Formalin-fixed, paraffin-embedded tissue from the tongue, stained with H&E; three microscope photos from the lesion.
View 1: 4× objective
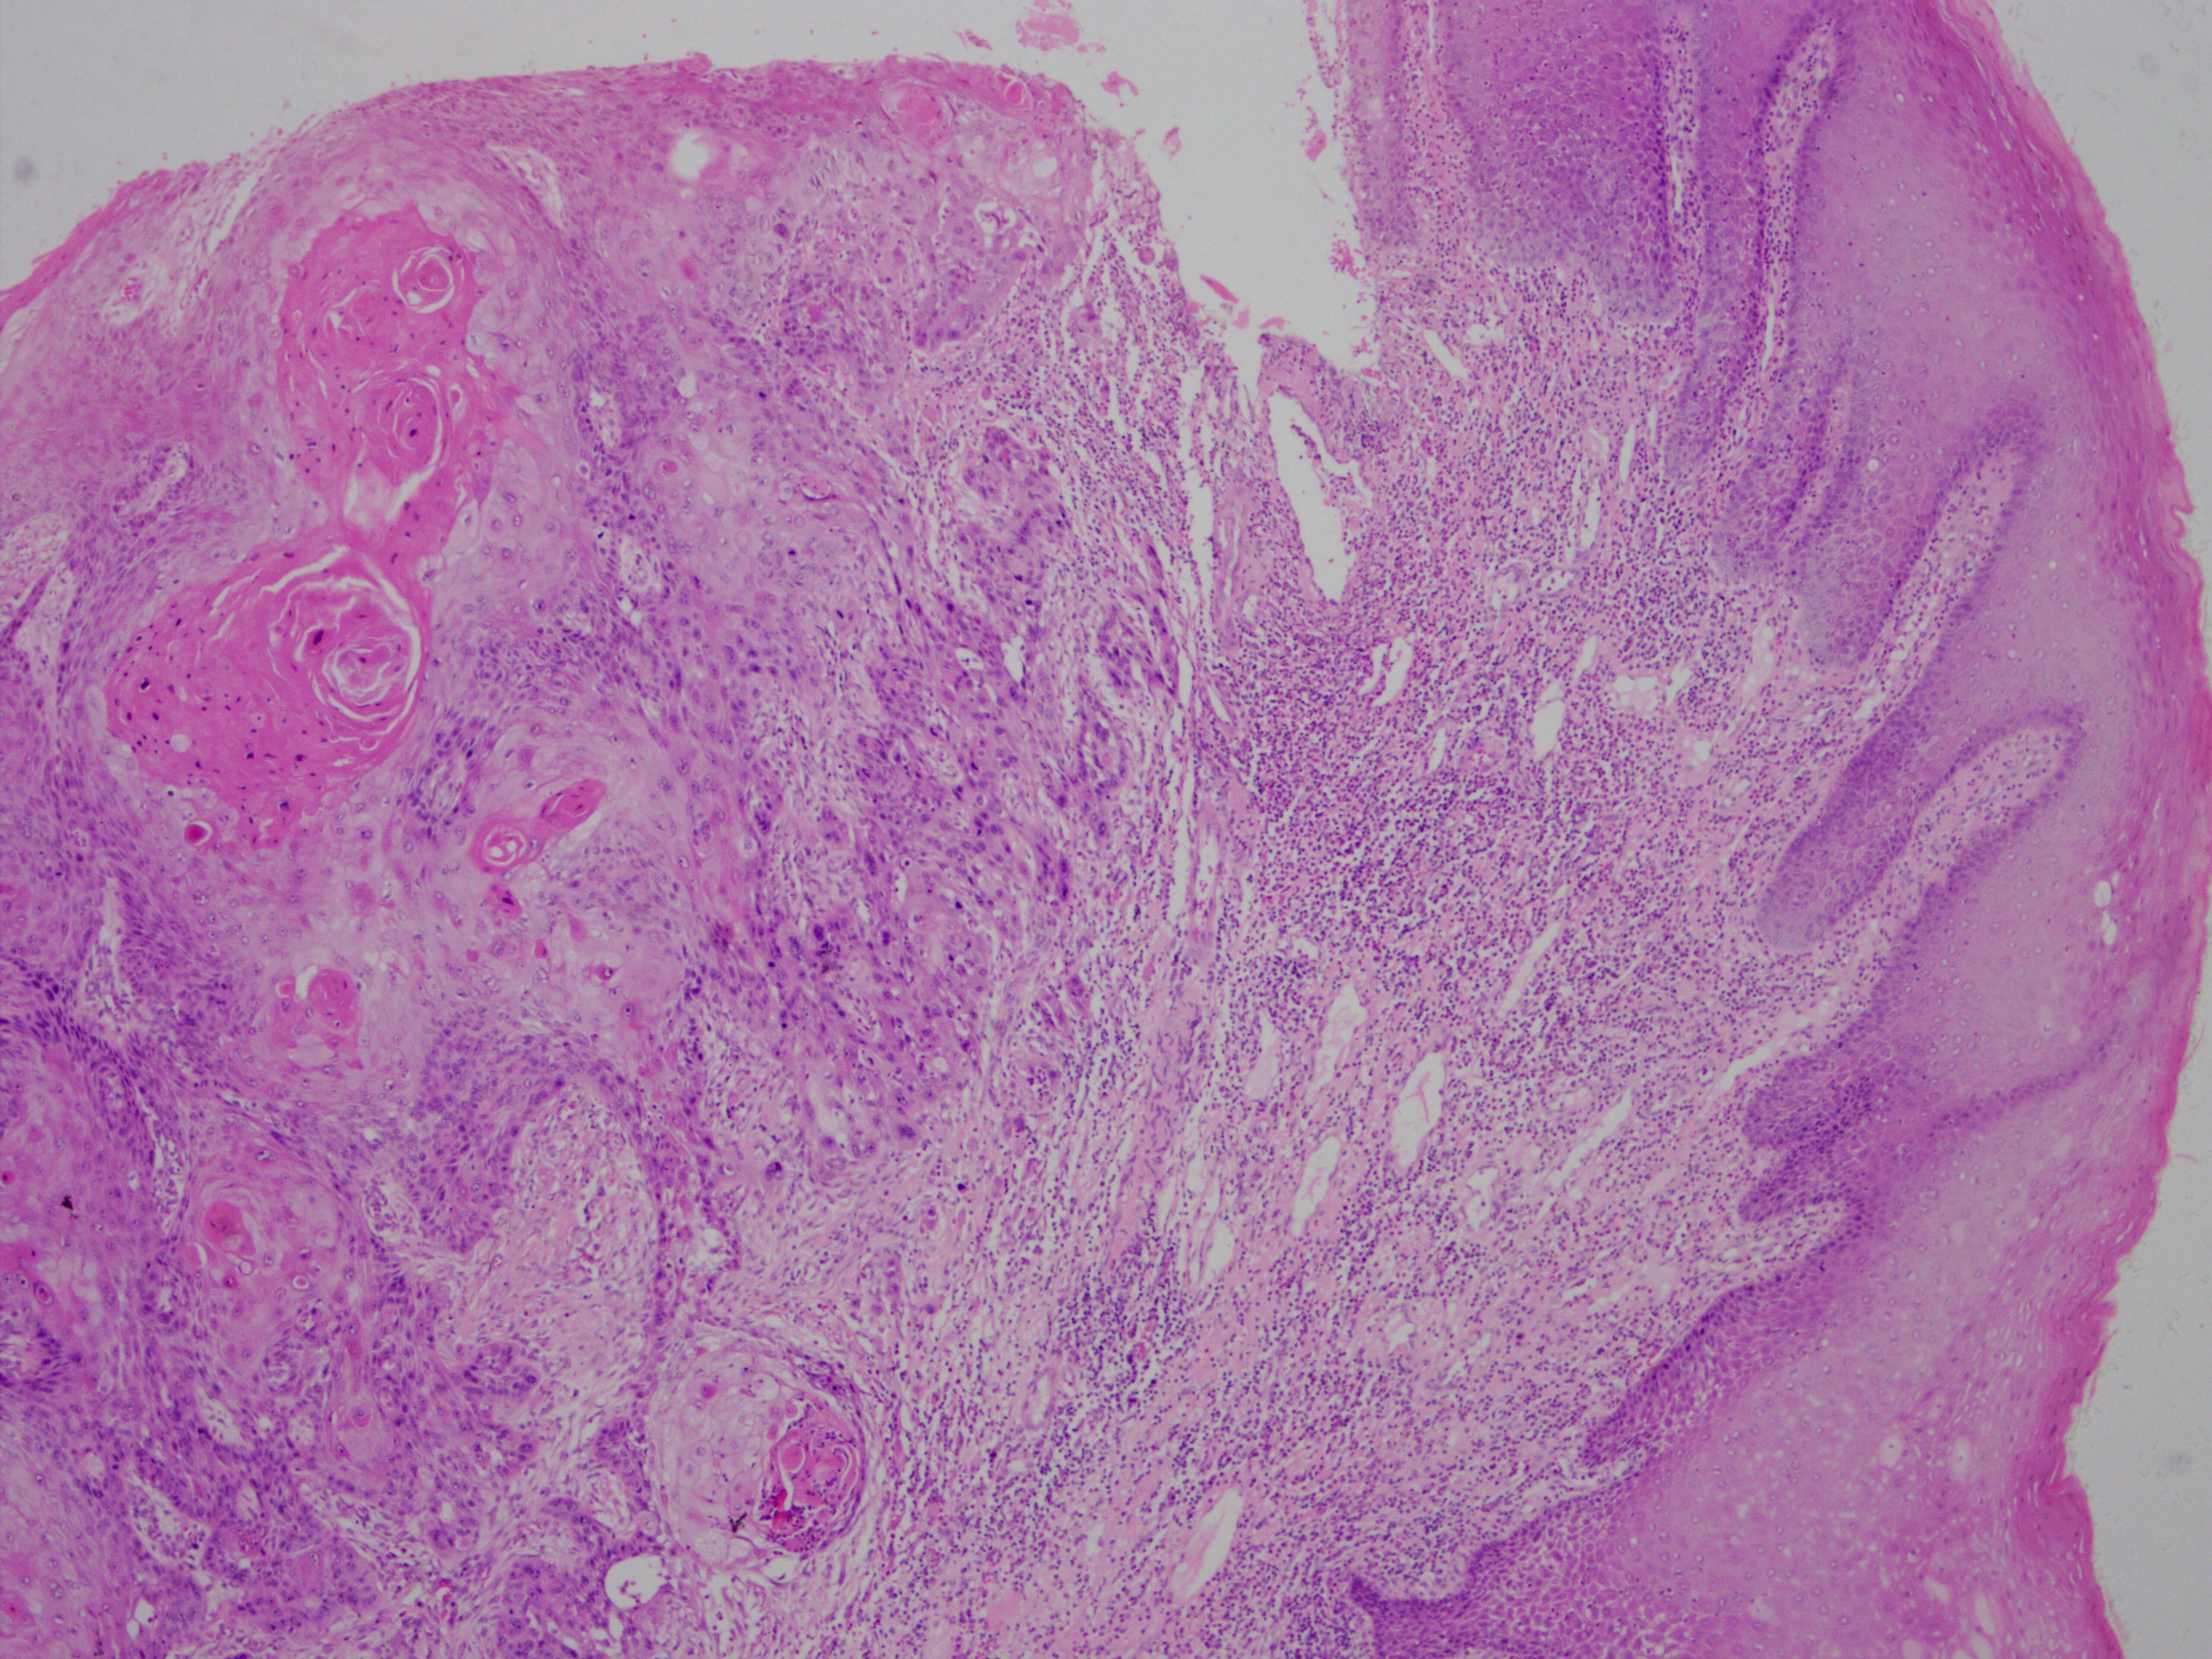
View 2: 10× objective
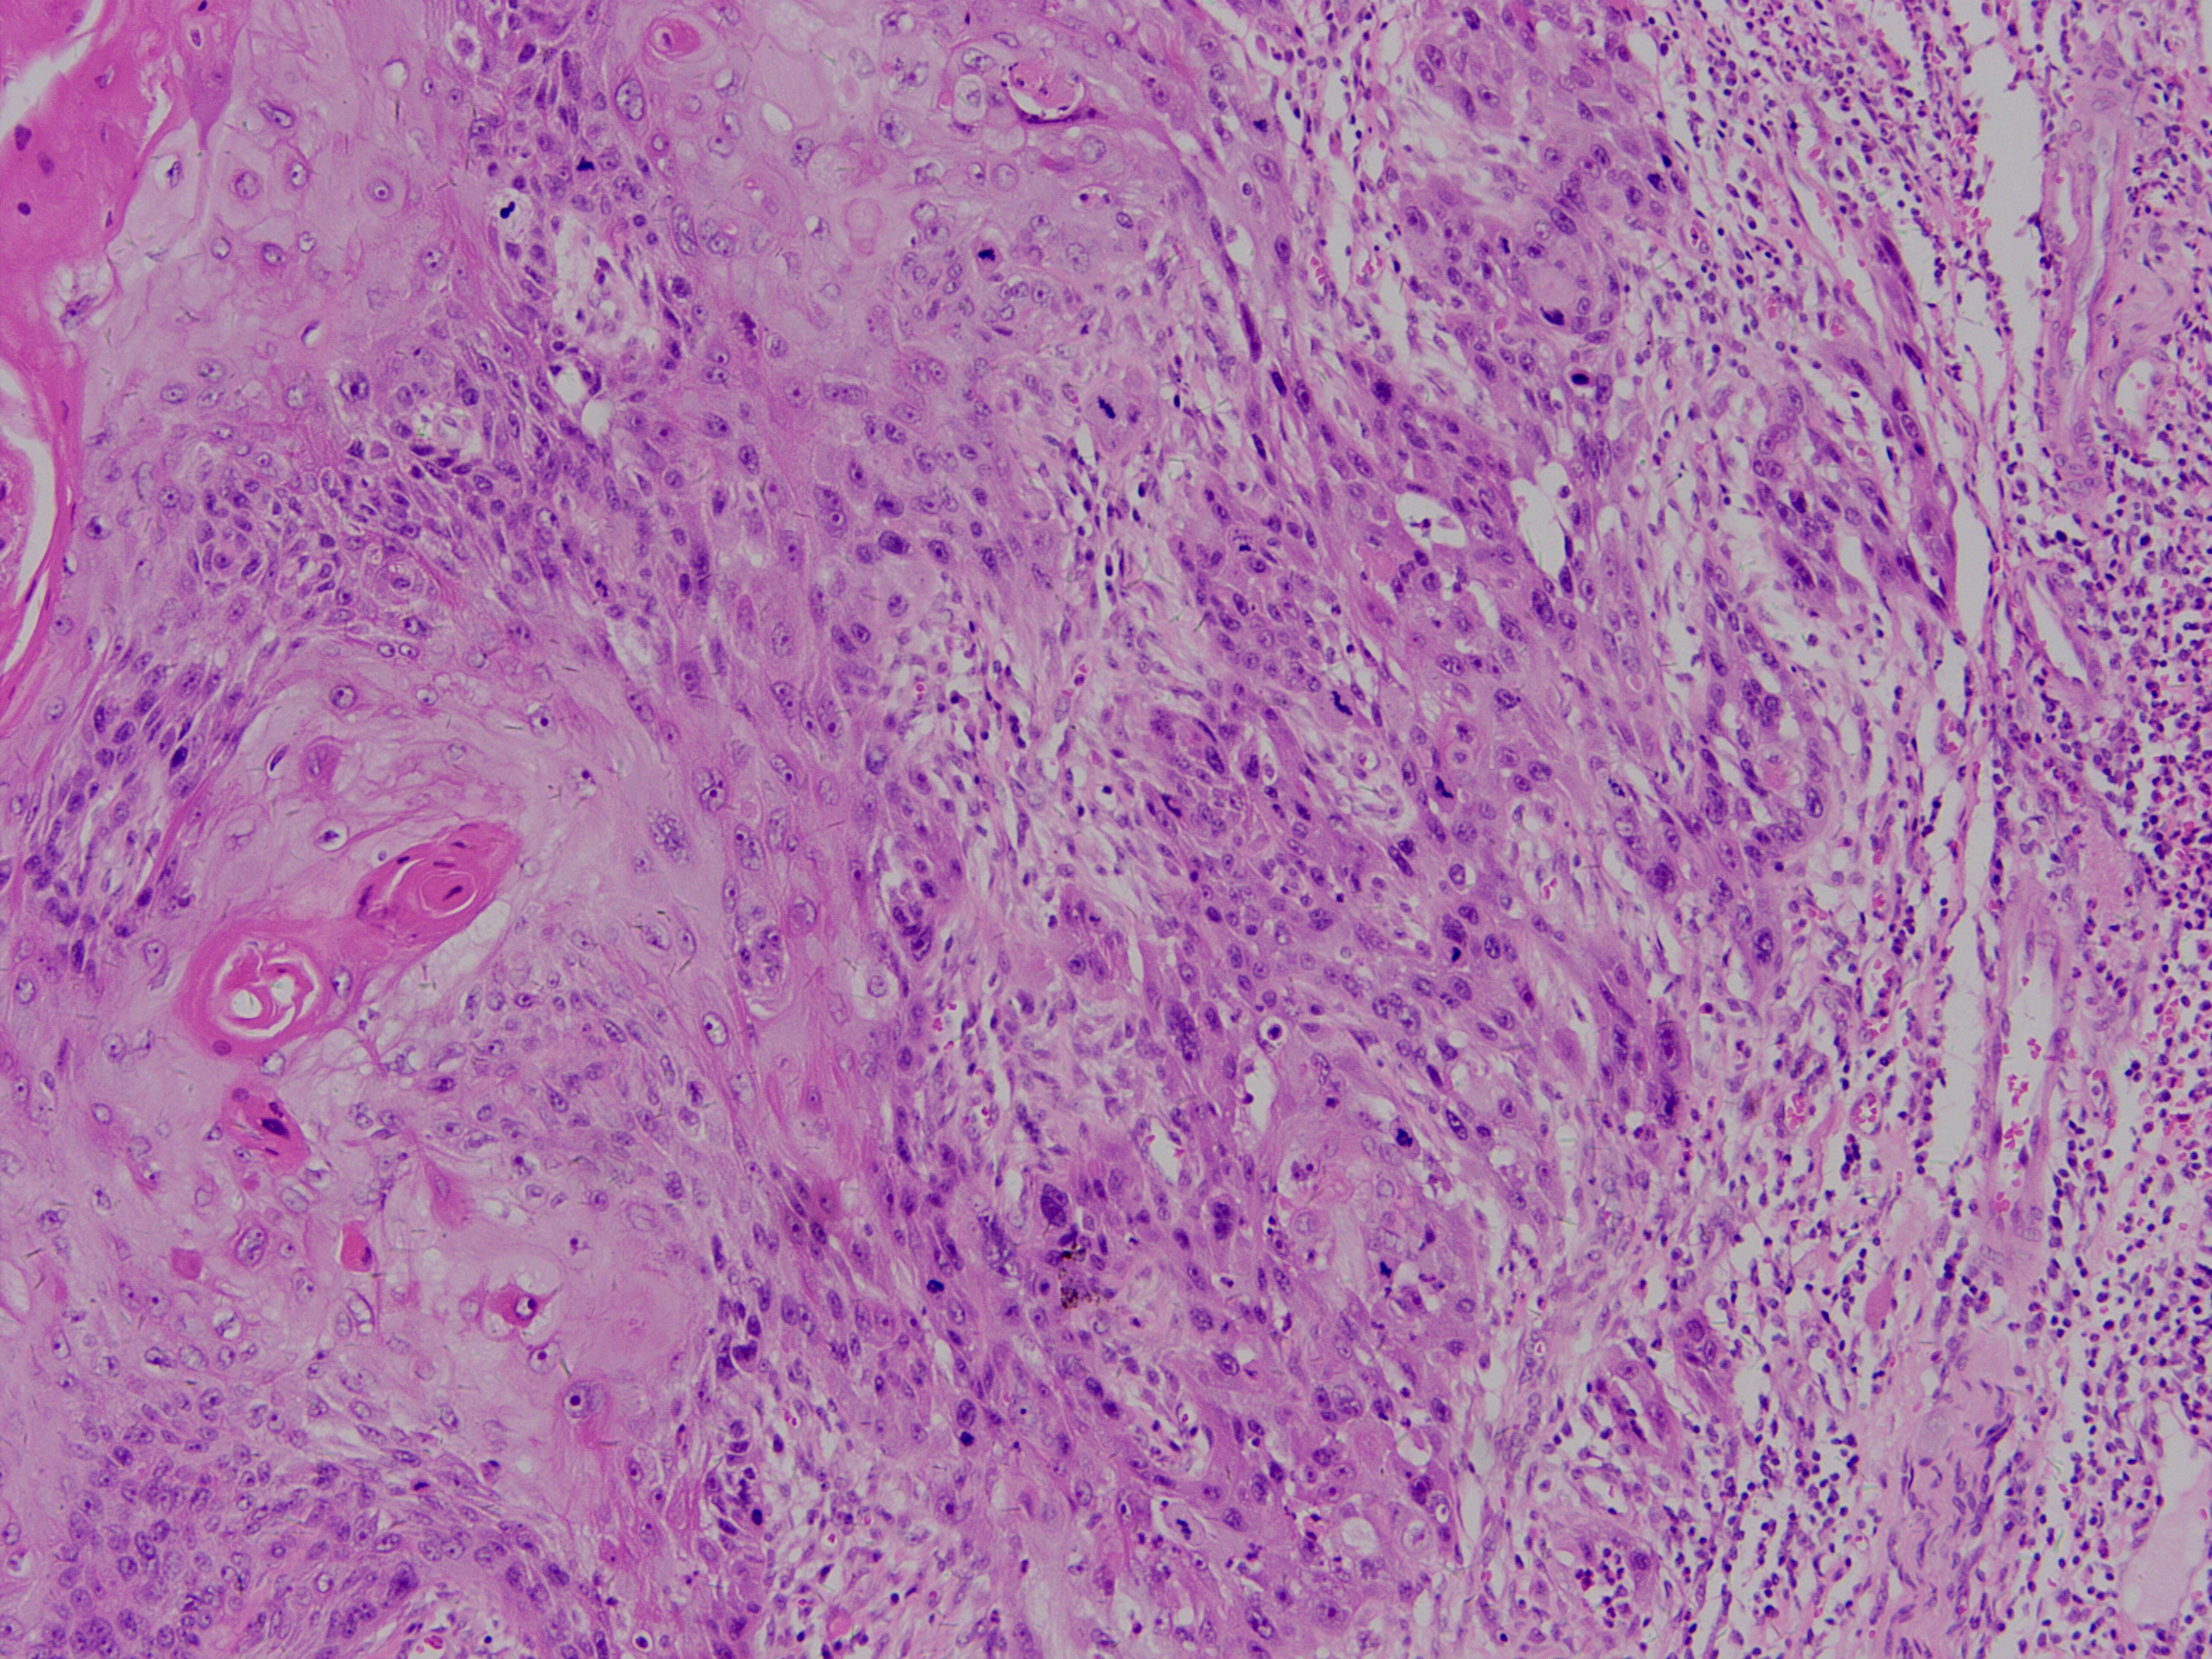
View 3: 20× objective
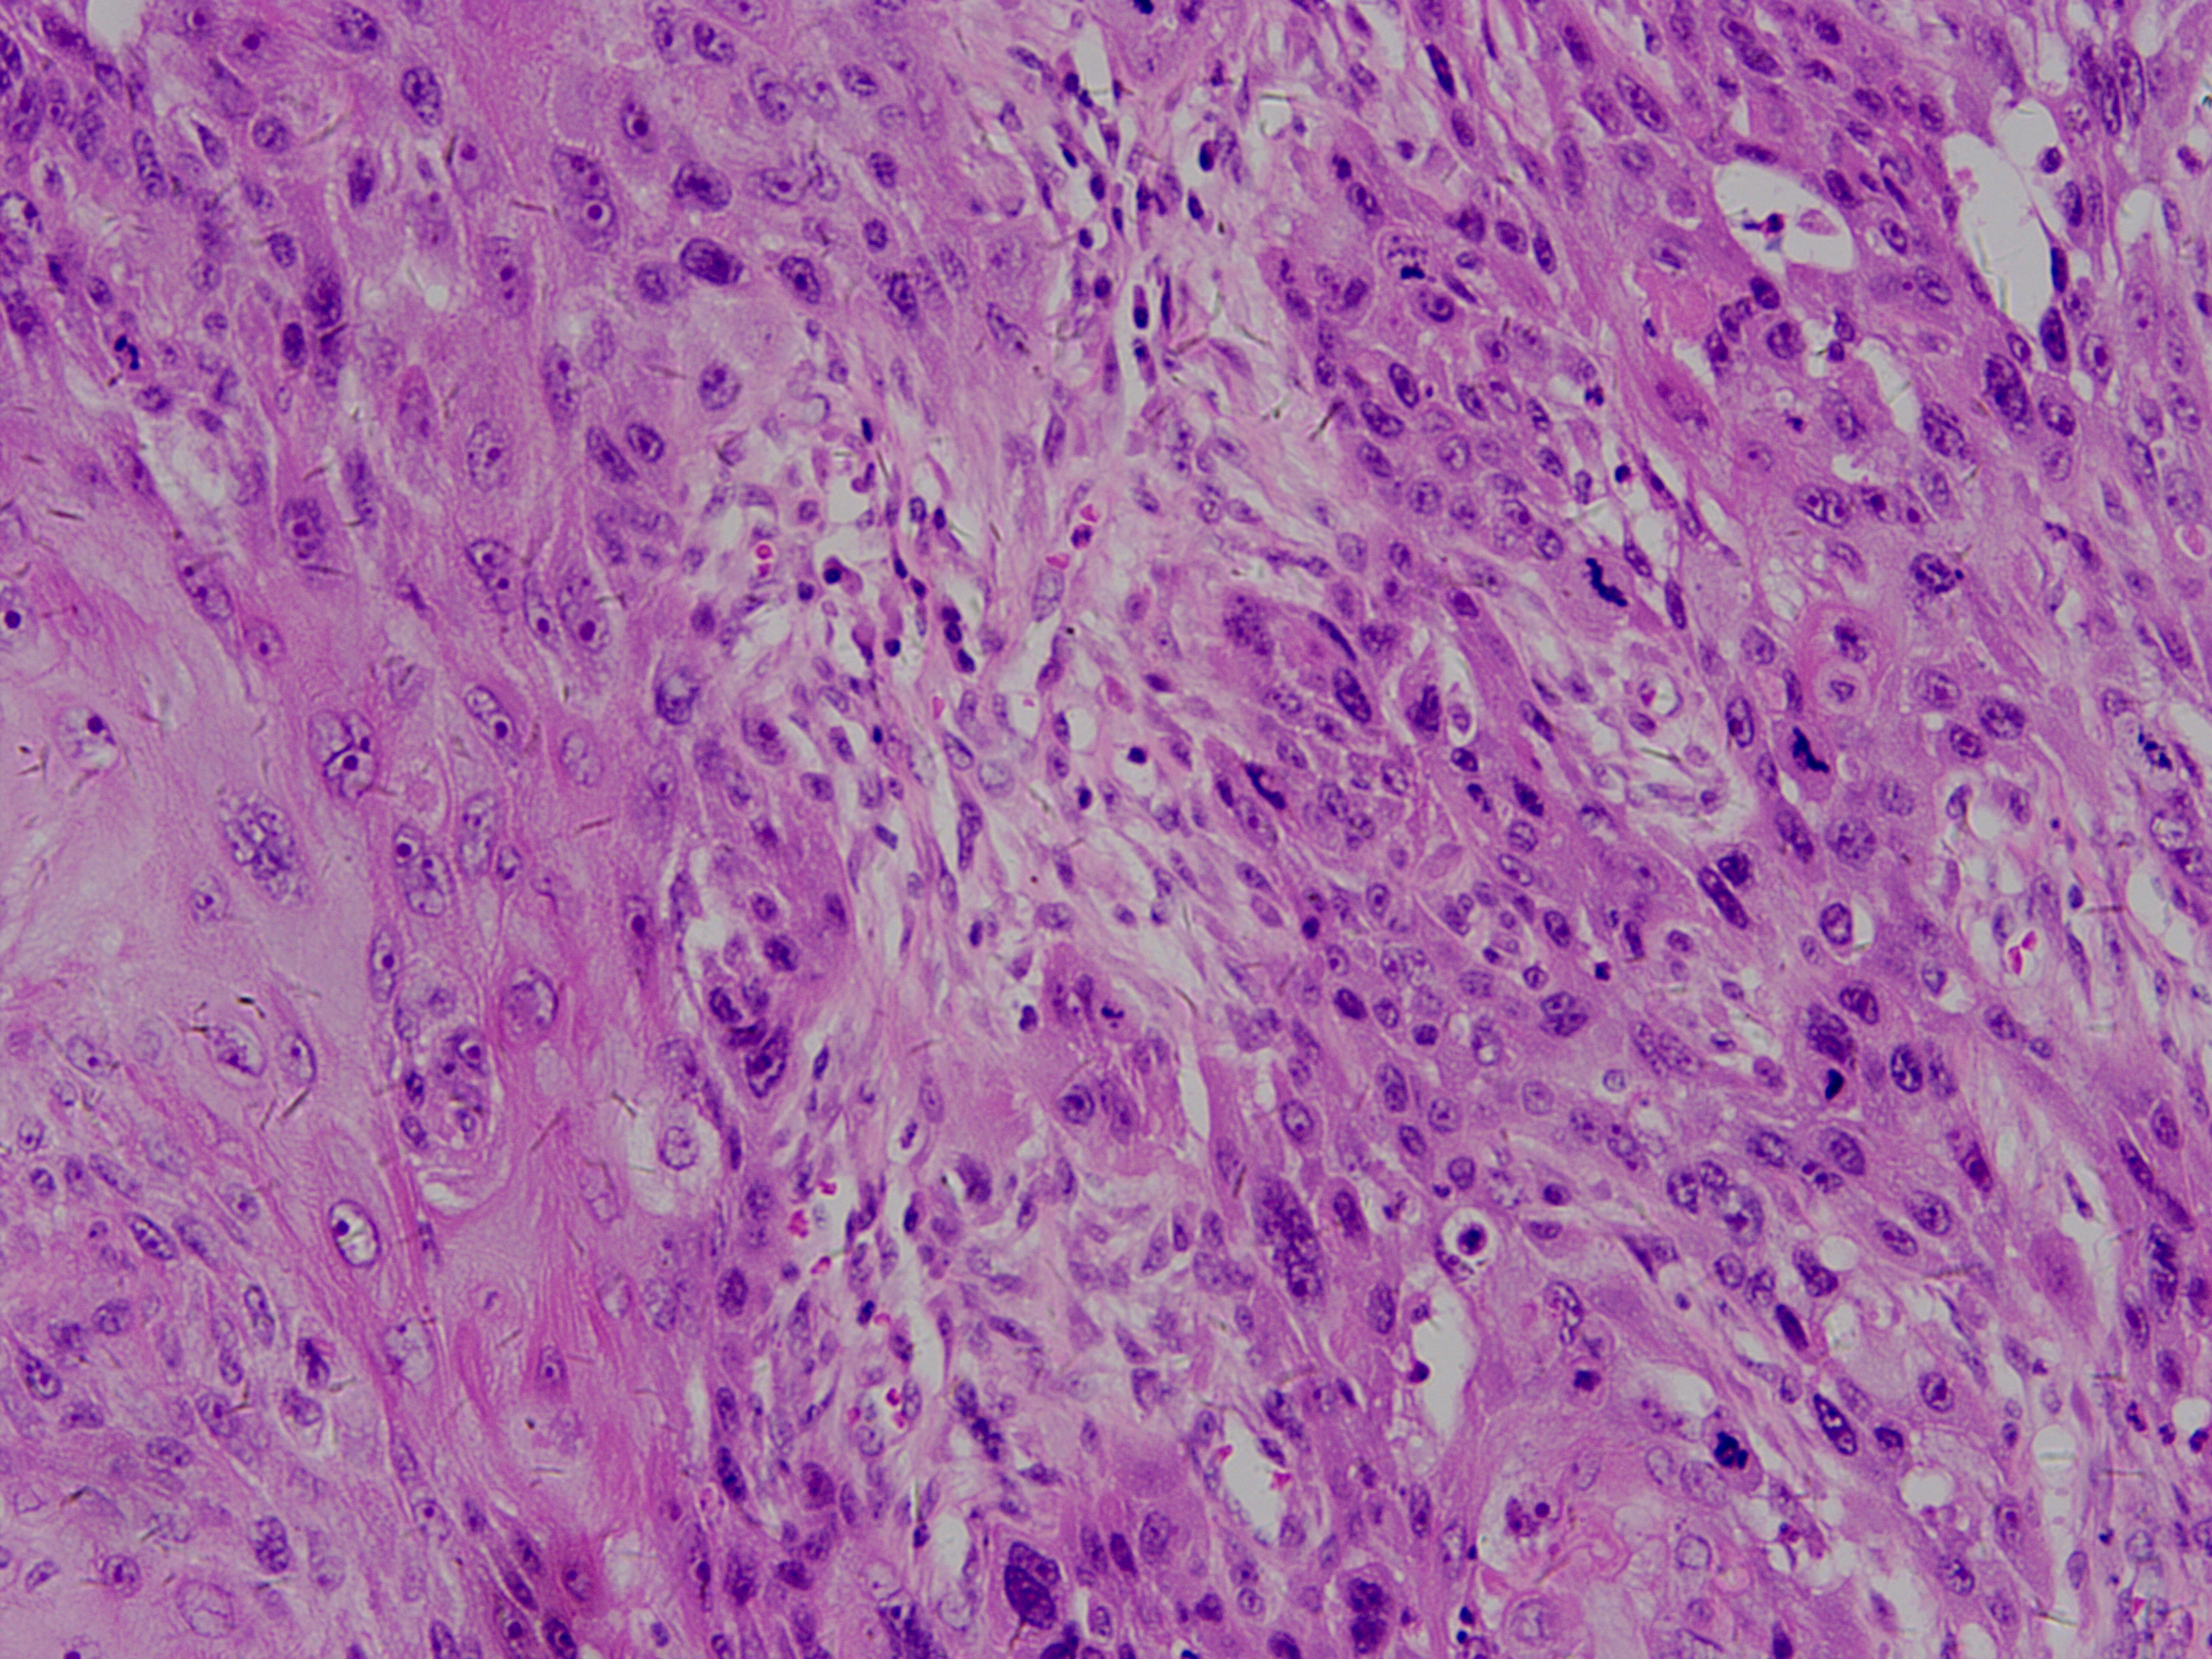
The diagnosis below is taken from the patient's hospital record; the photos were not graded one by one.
{"diagnosis": "oral squamous cell carcinoma", "differentiation": "well differentiated"}